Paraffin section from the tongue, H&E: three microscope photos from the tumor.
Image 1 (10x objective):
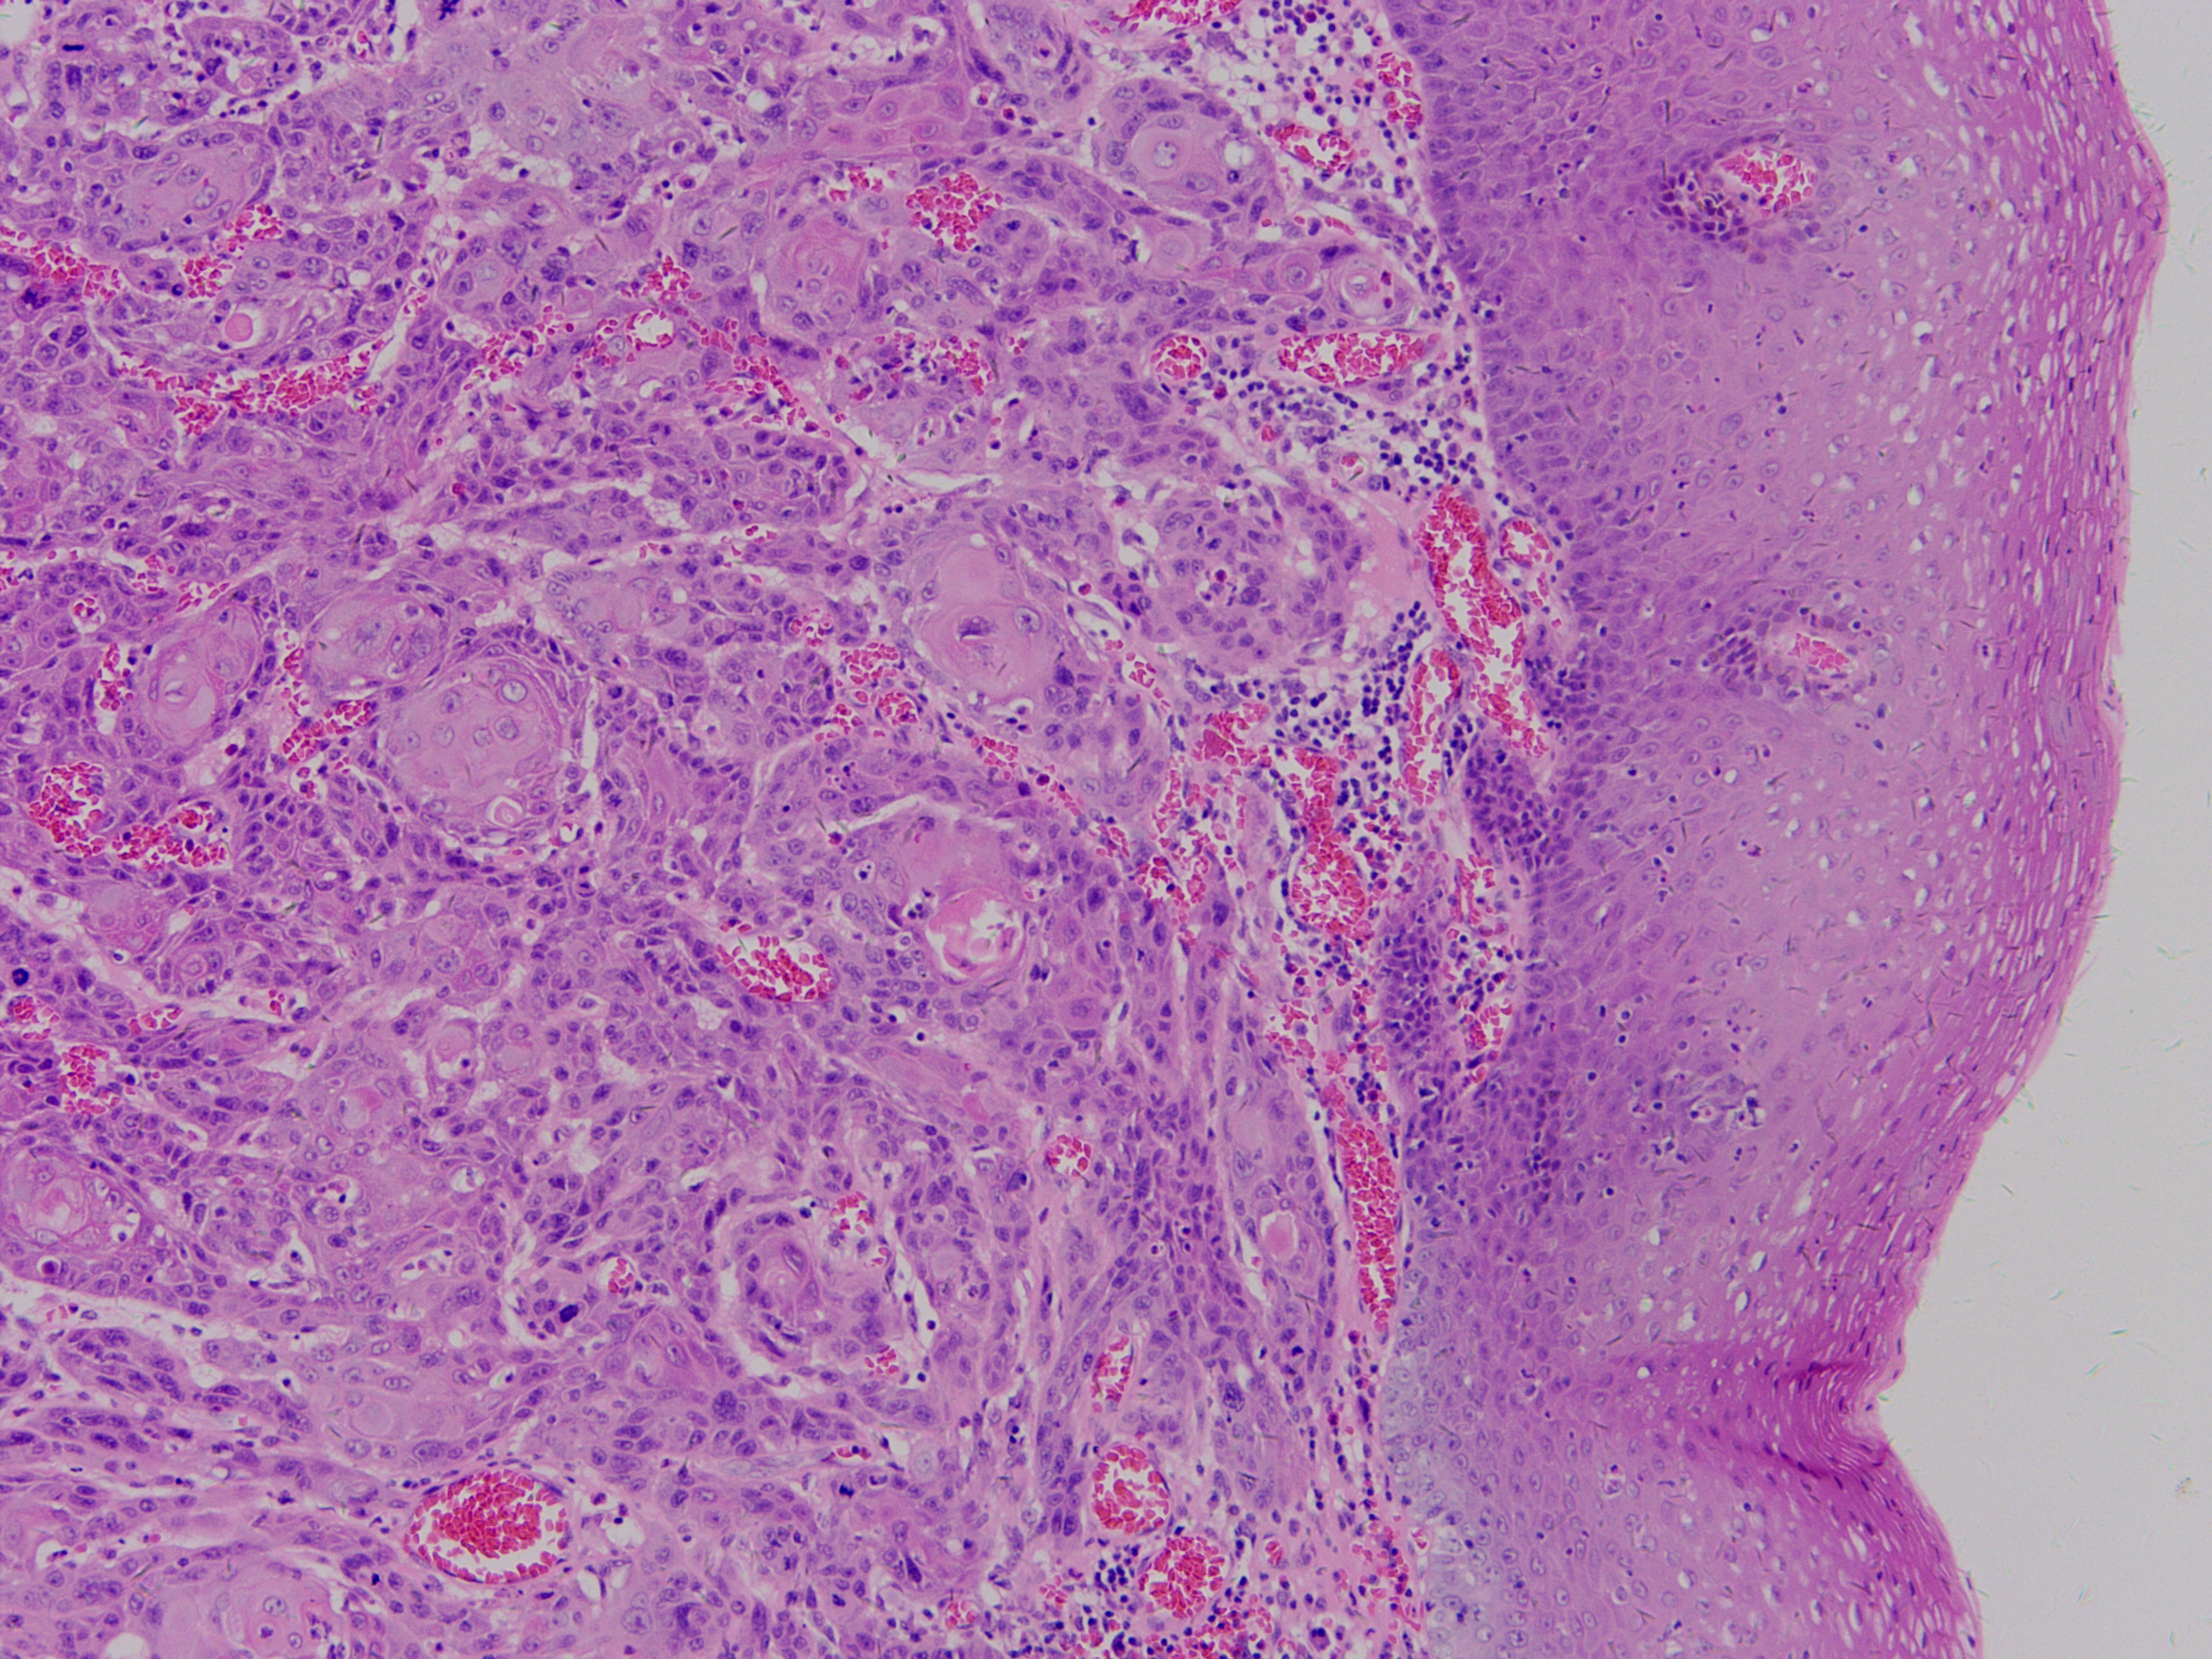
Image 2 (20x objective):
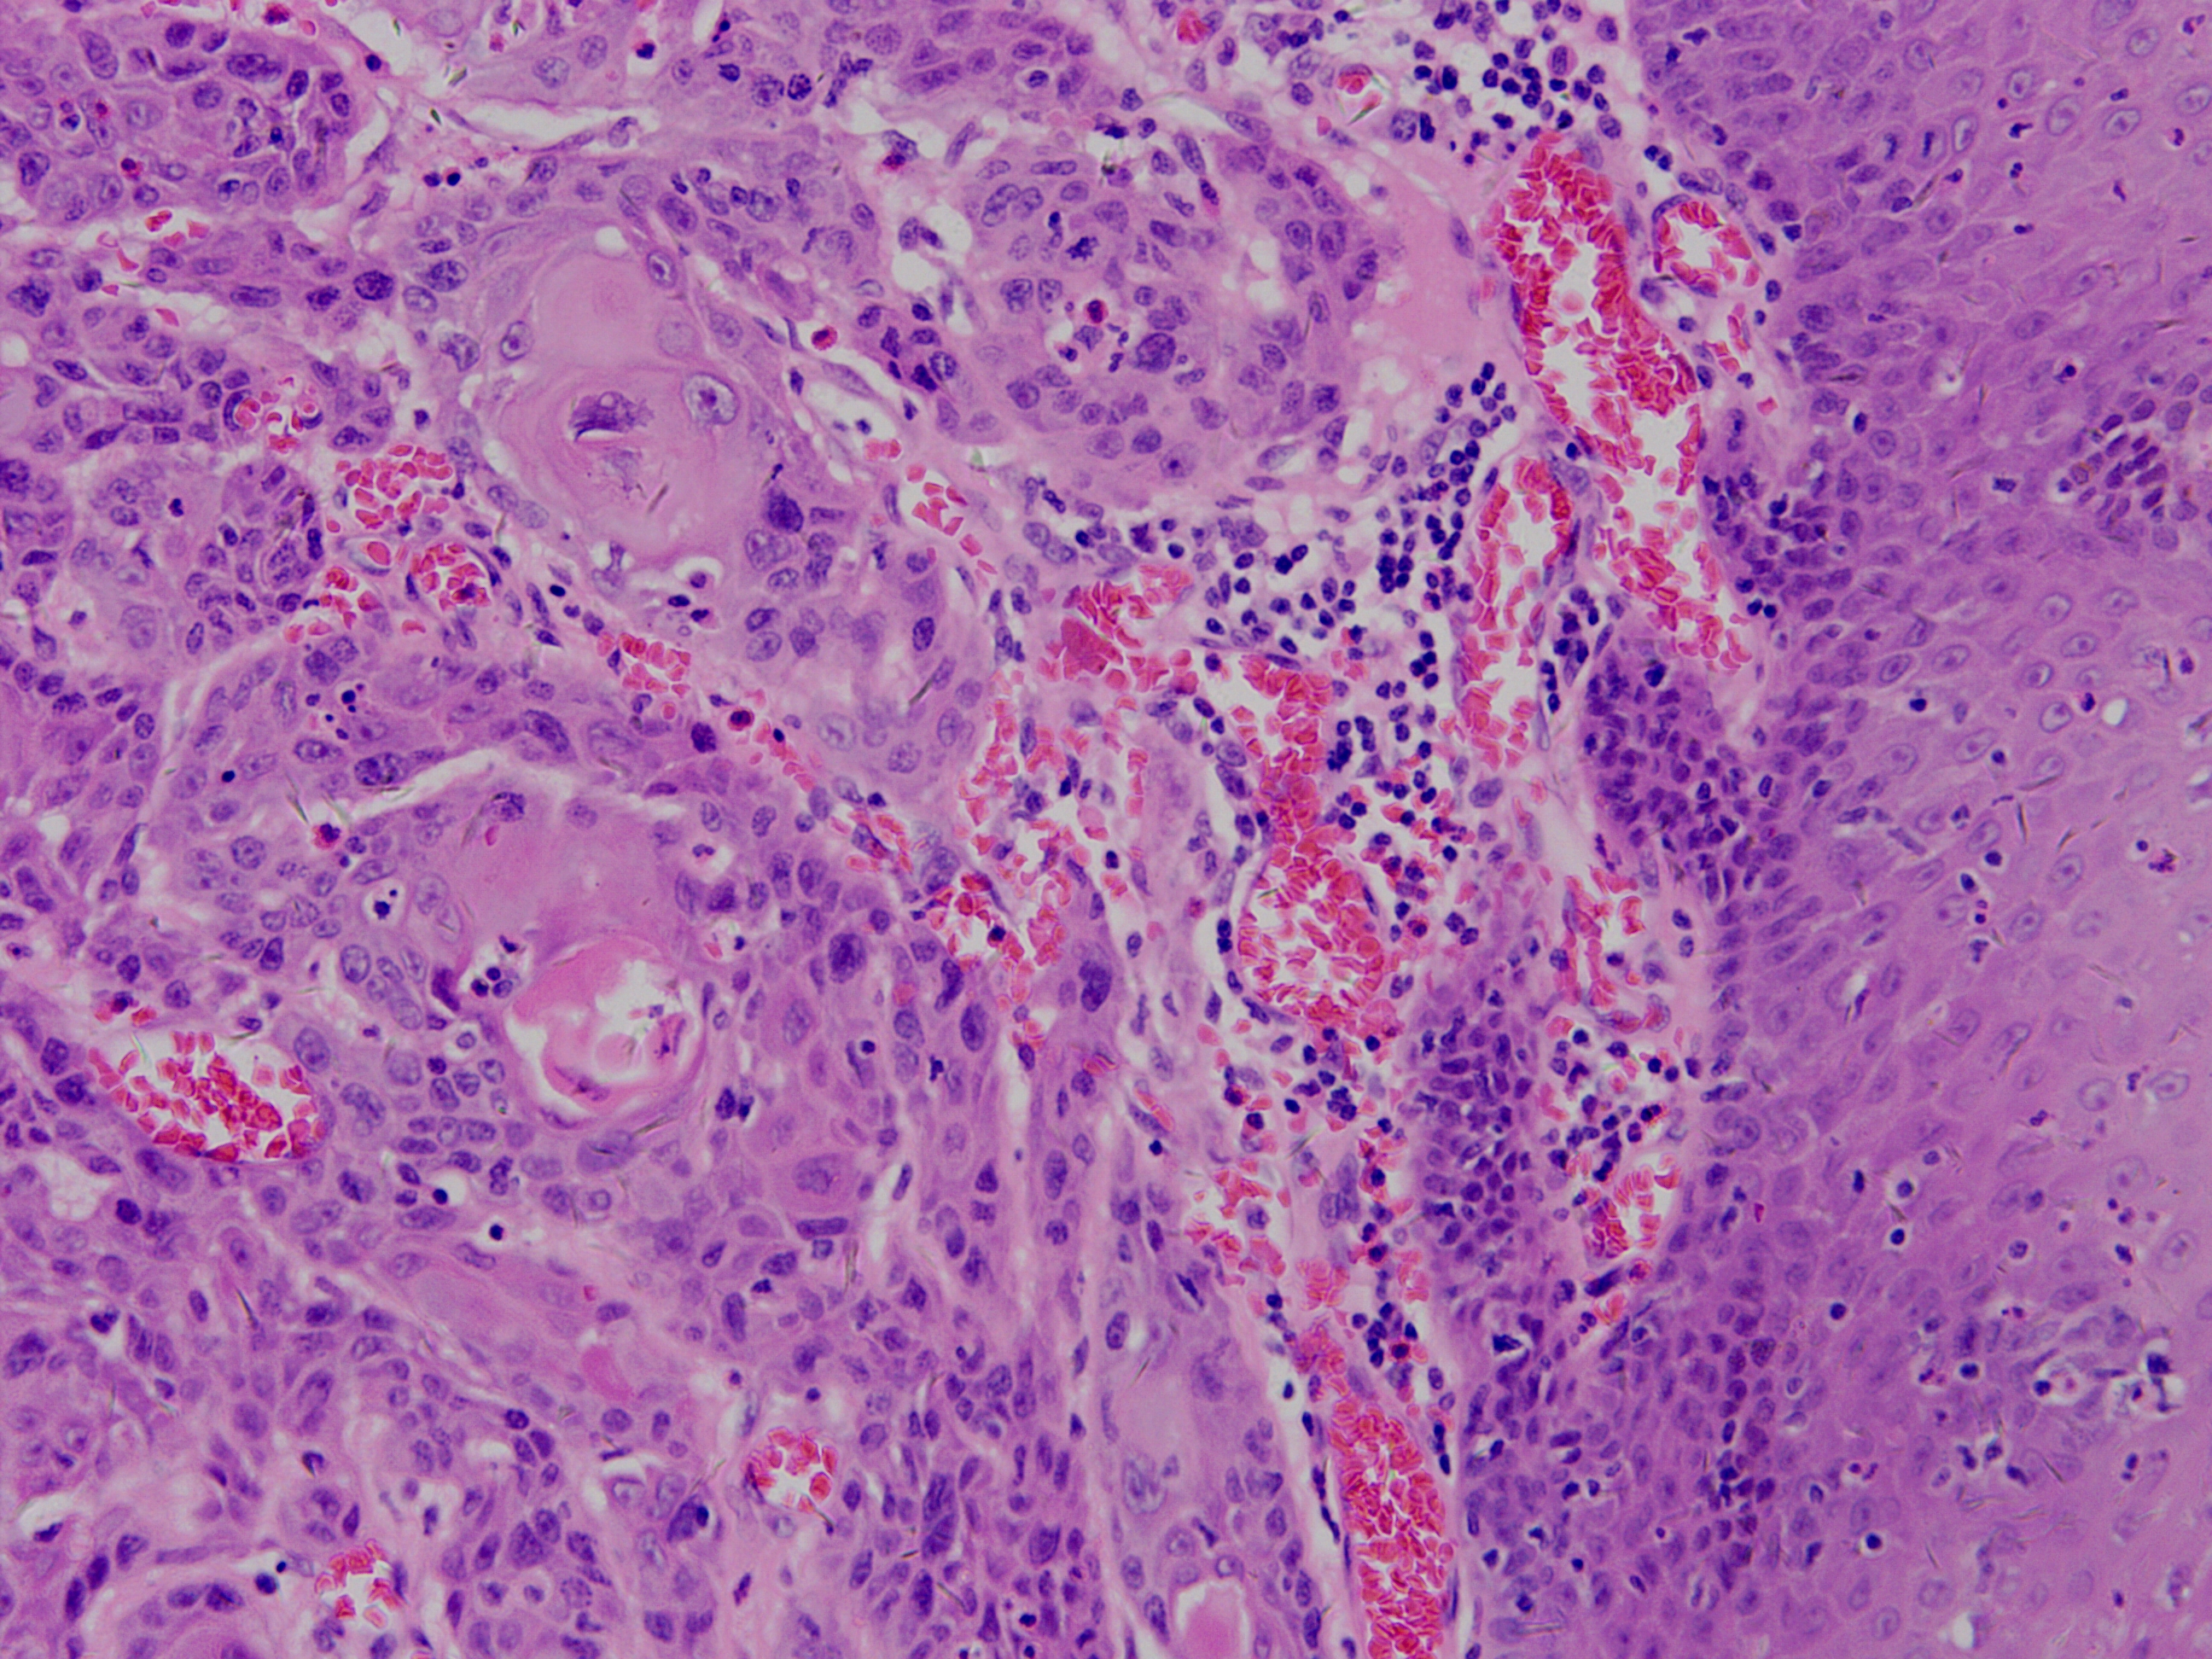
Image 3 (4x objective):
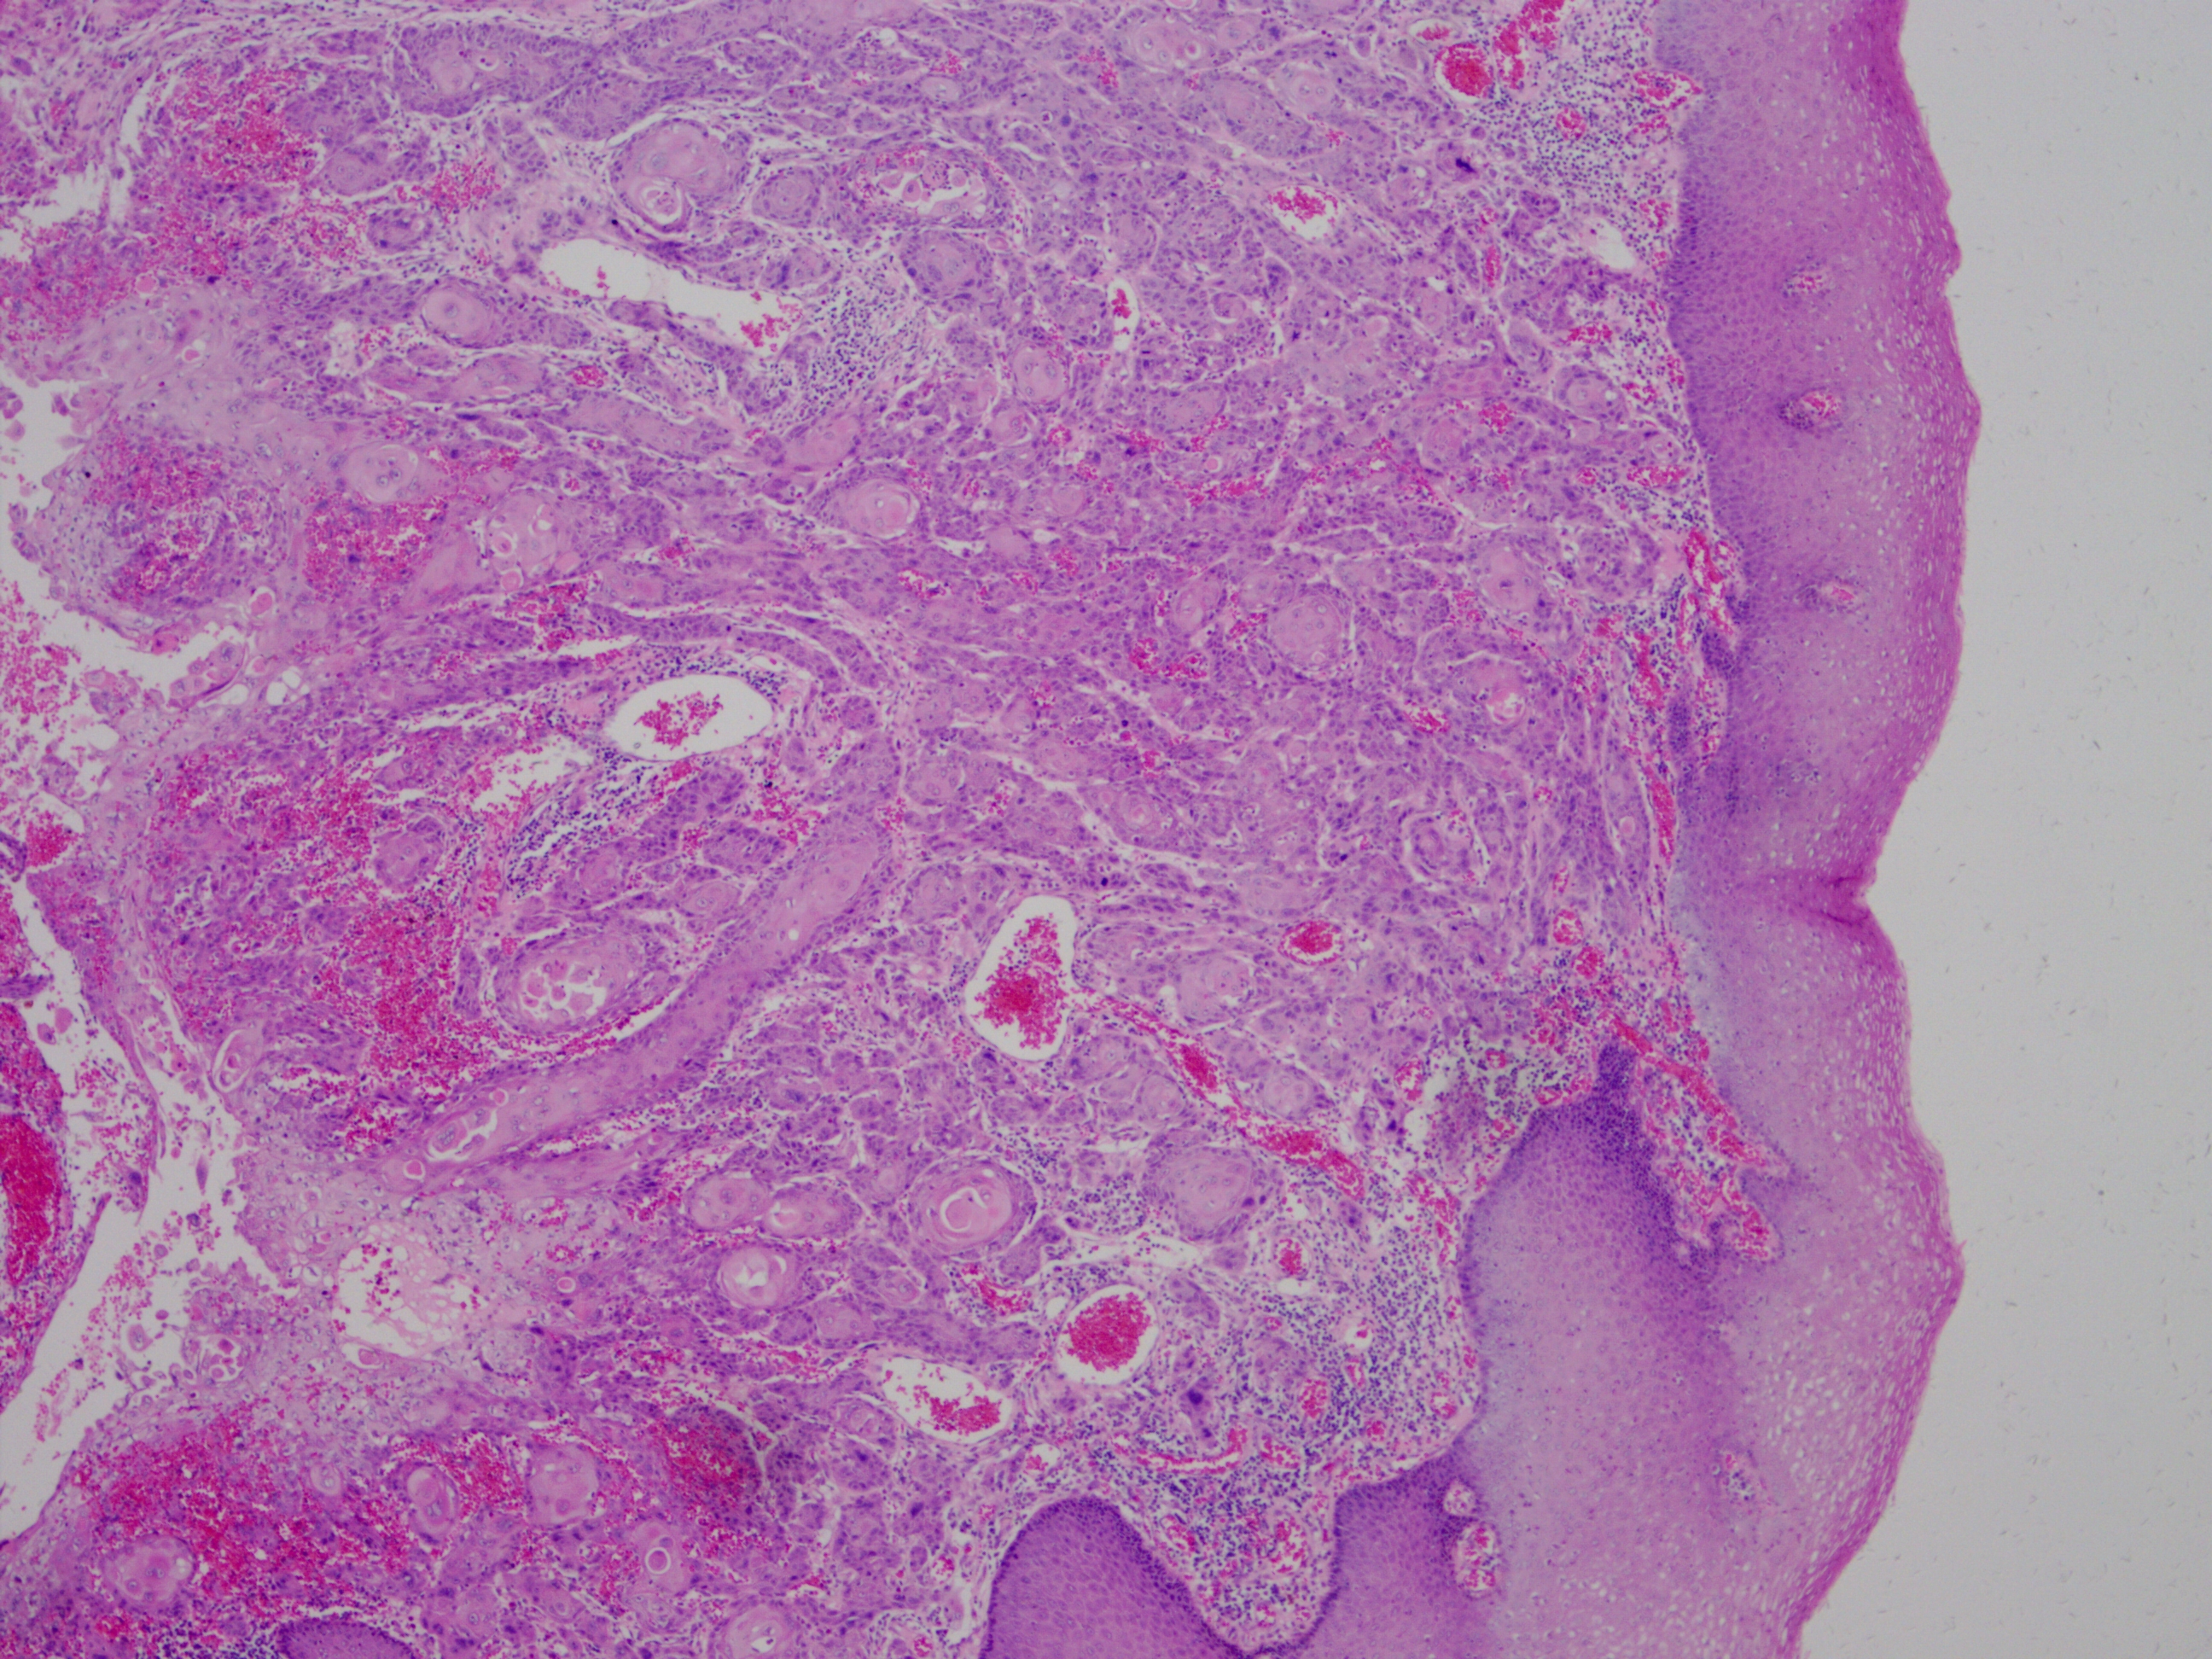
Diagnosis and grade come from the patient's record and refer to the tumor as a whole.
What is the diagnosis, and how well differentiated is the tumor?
Squamous cell carcinoma (SCC), well differentiated.